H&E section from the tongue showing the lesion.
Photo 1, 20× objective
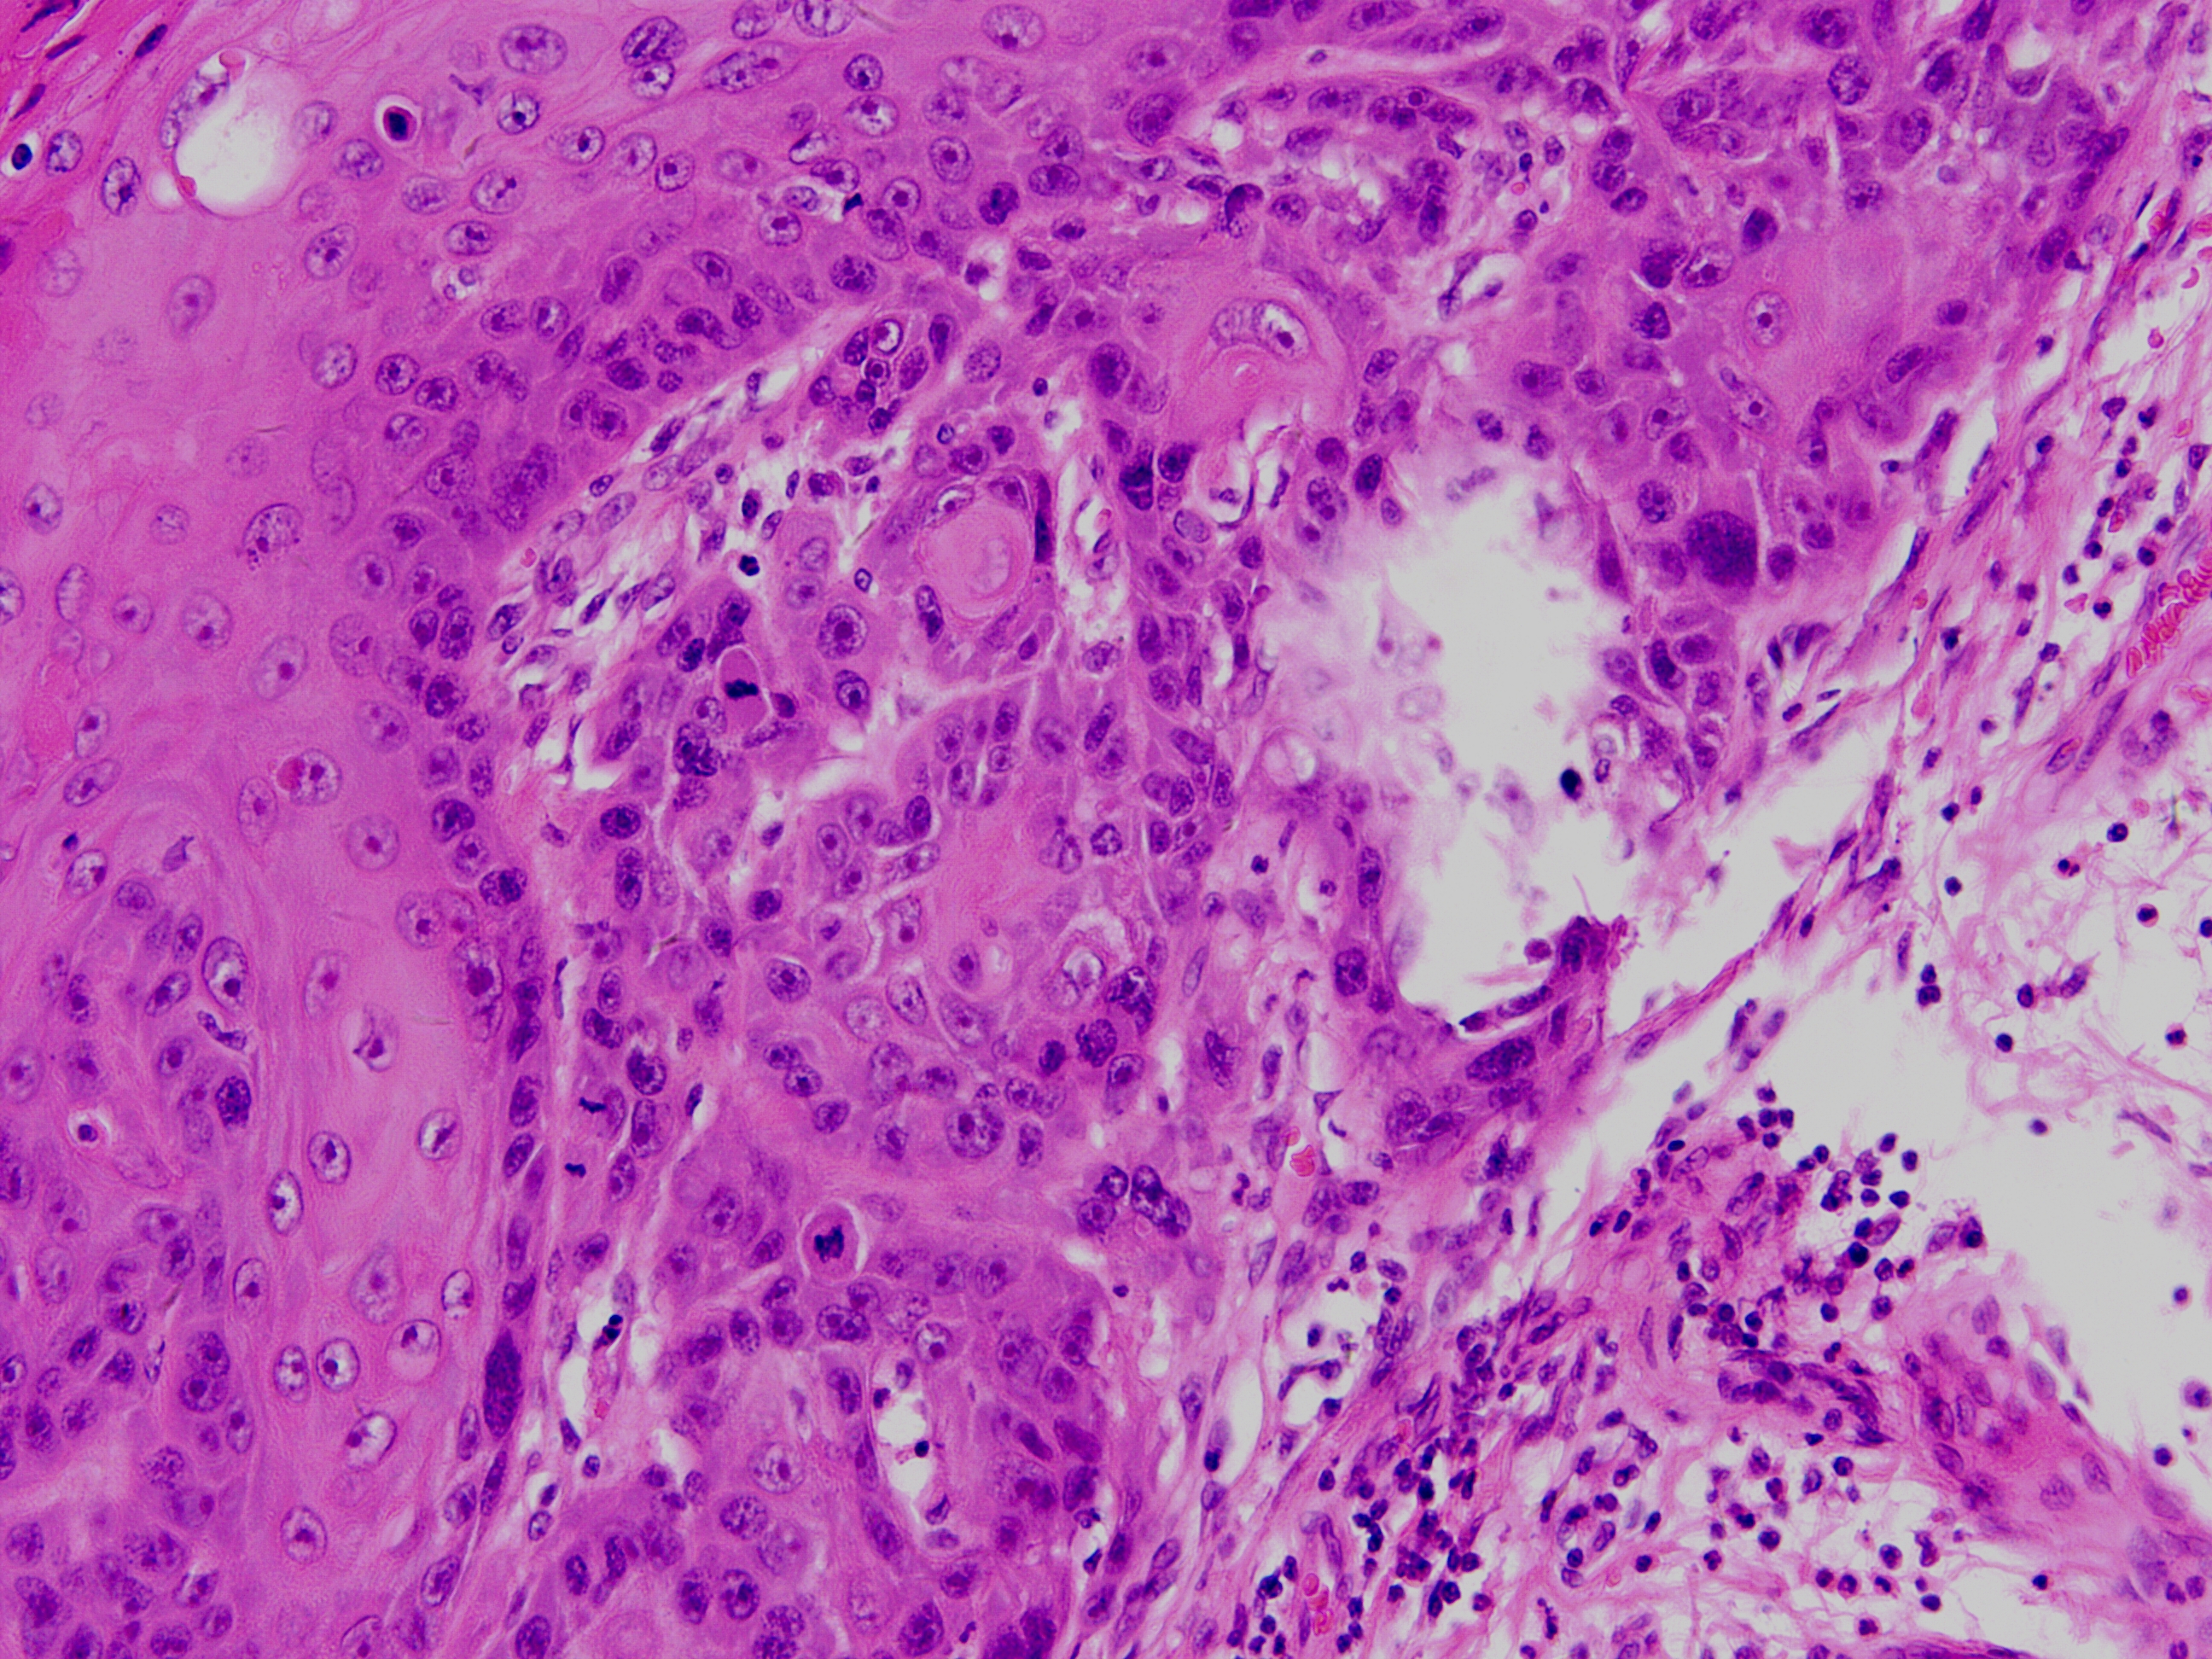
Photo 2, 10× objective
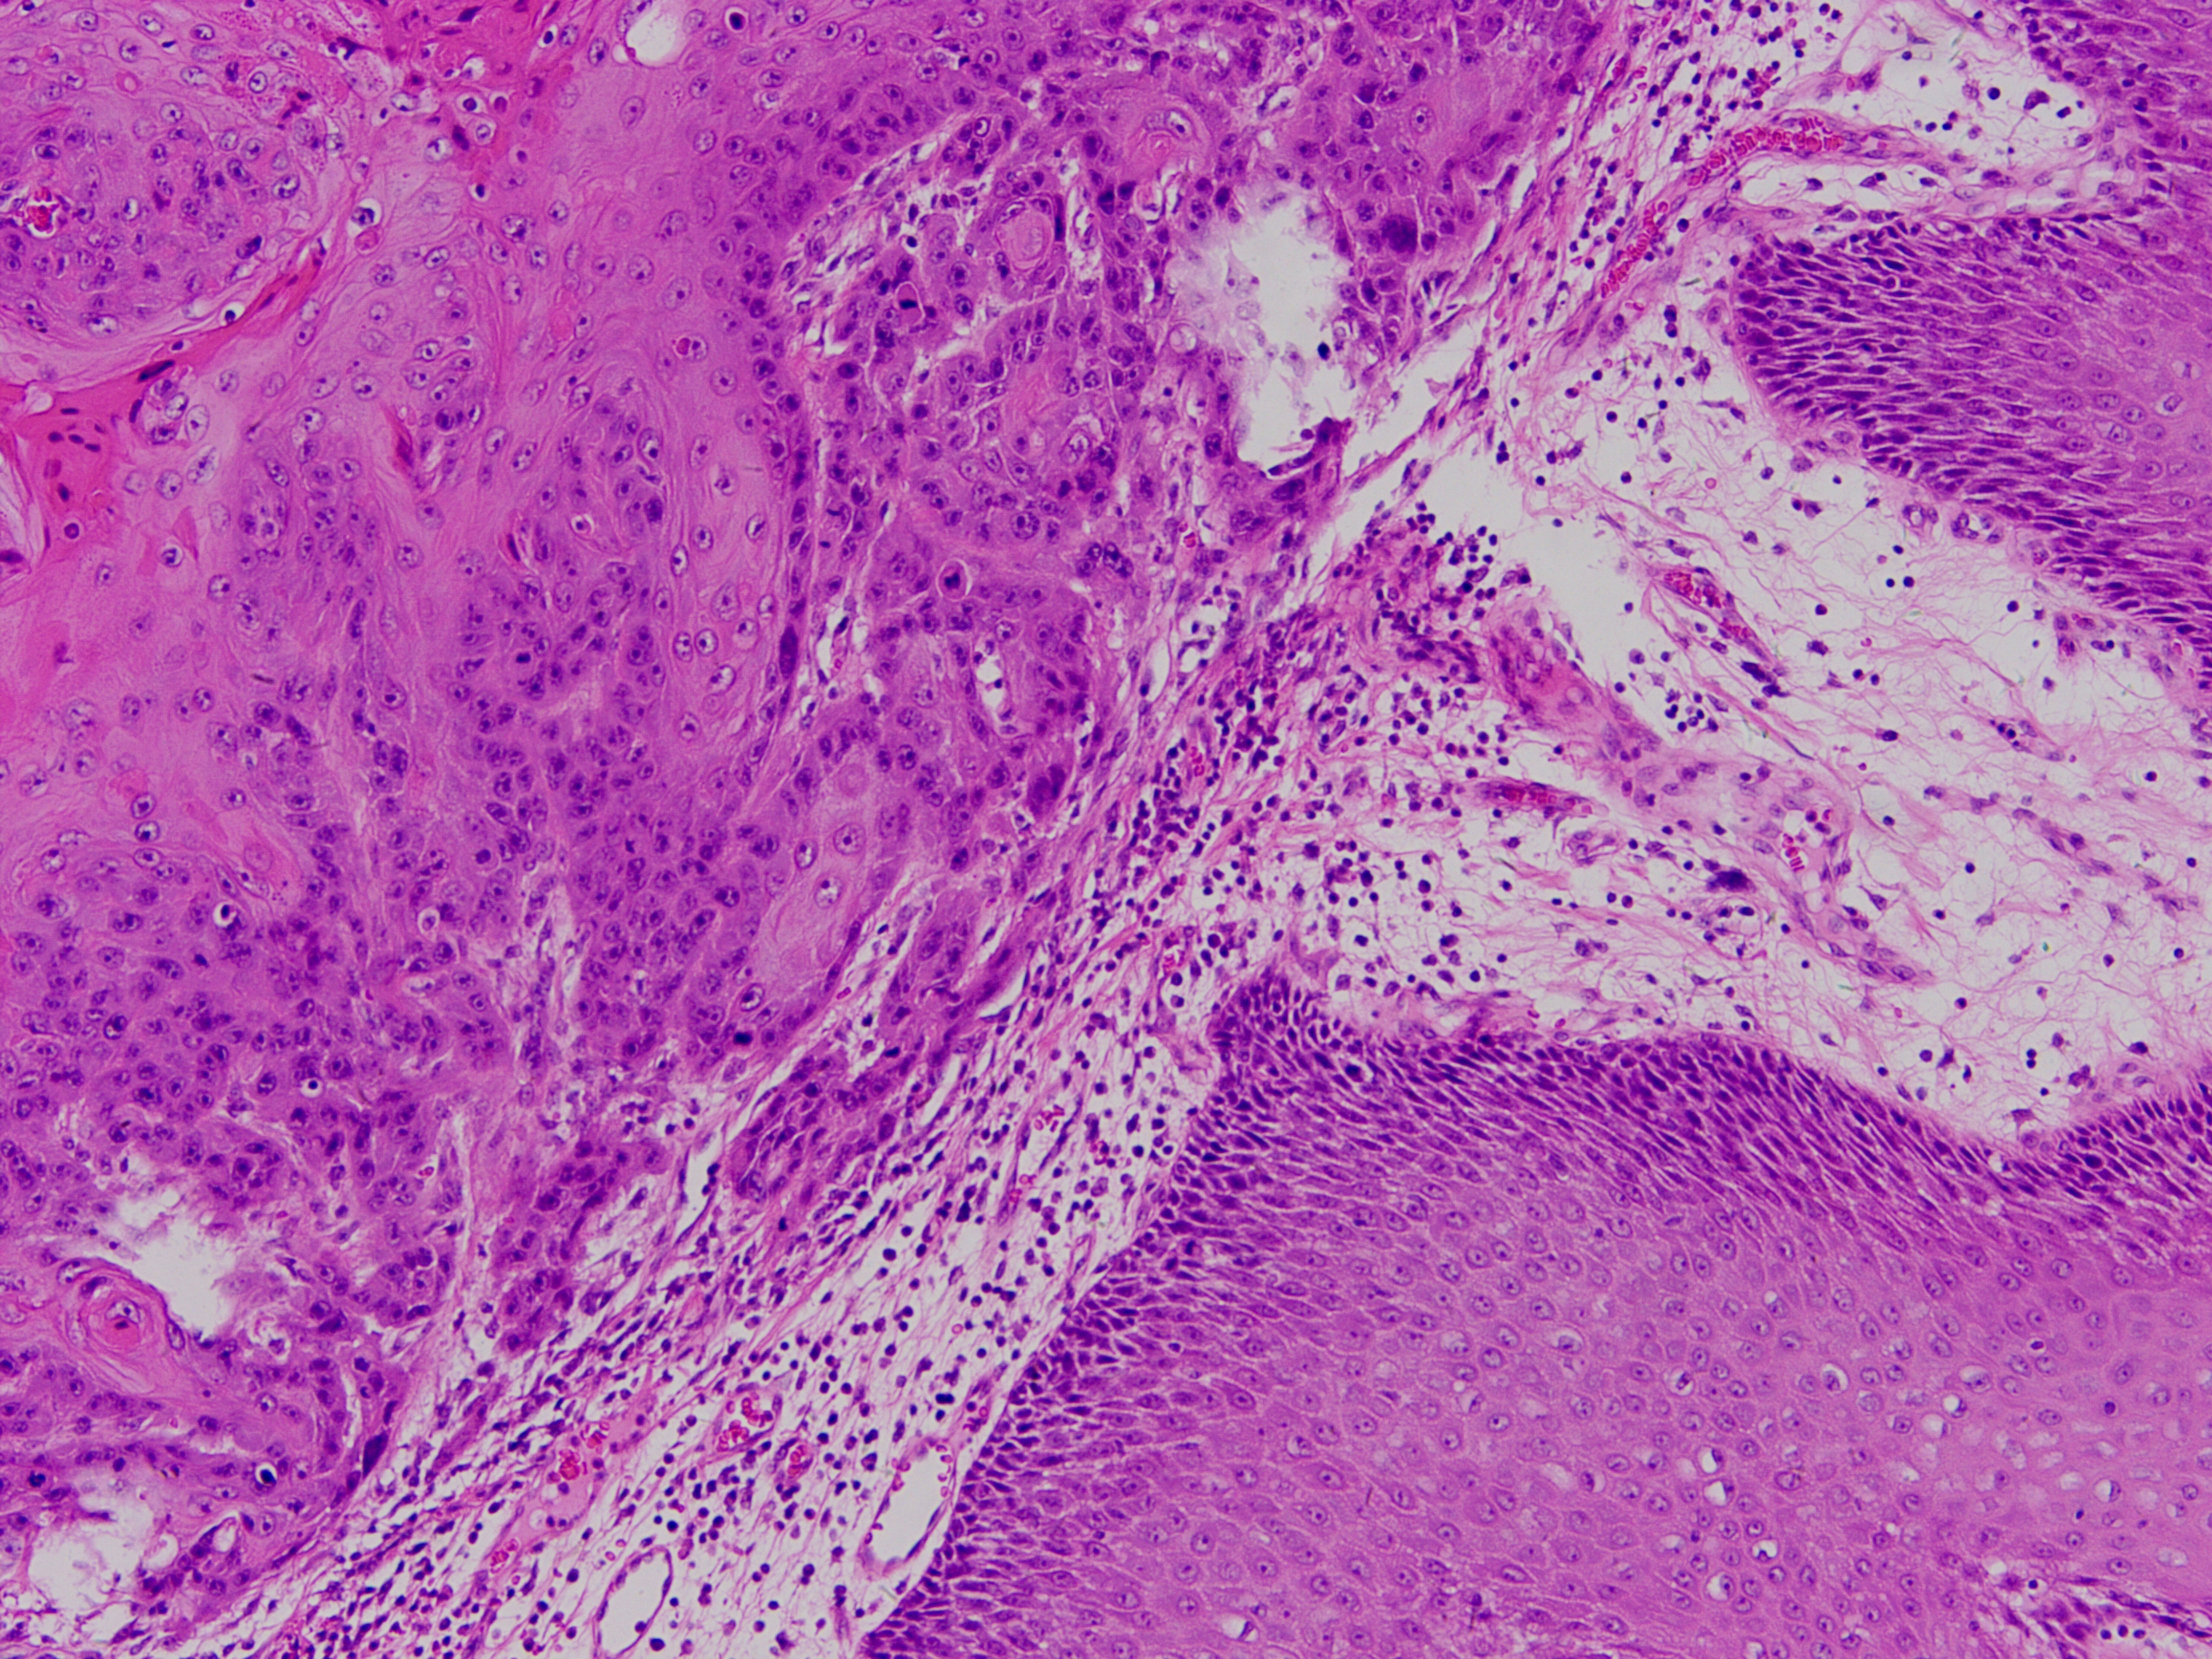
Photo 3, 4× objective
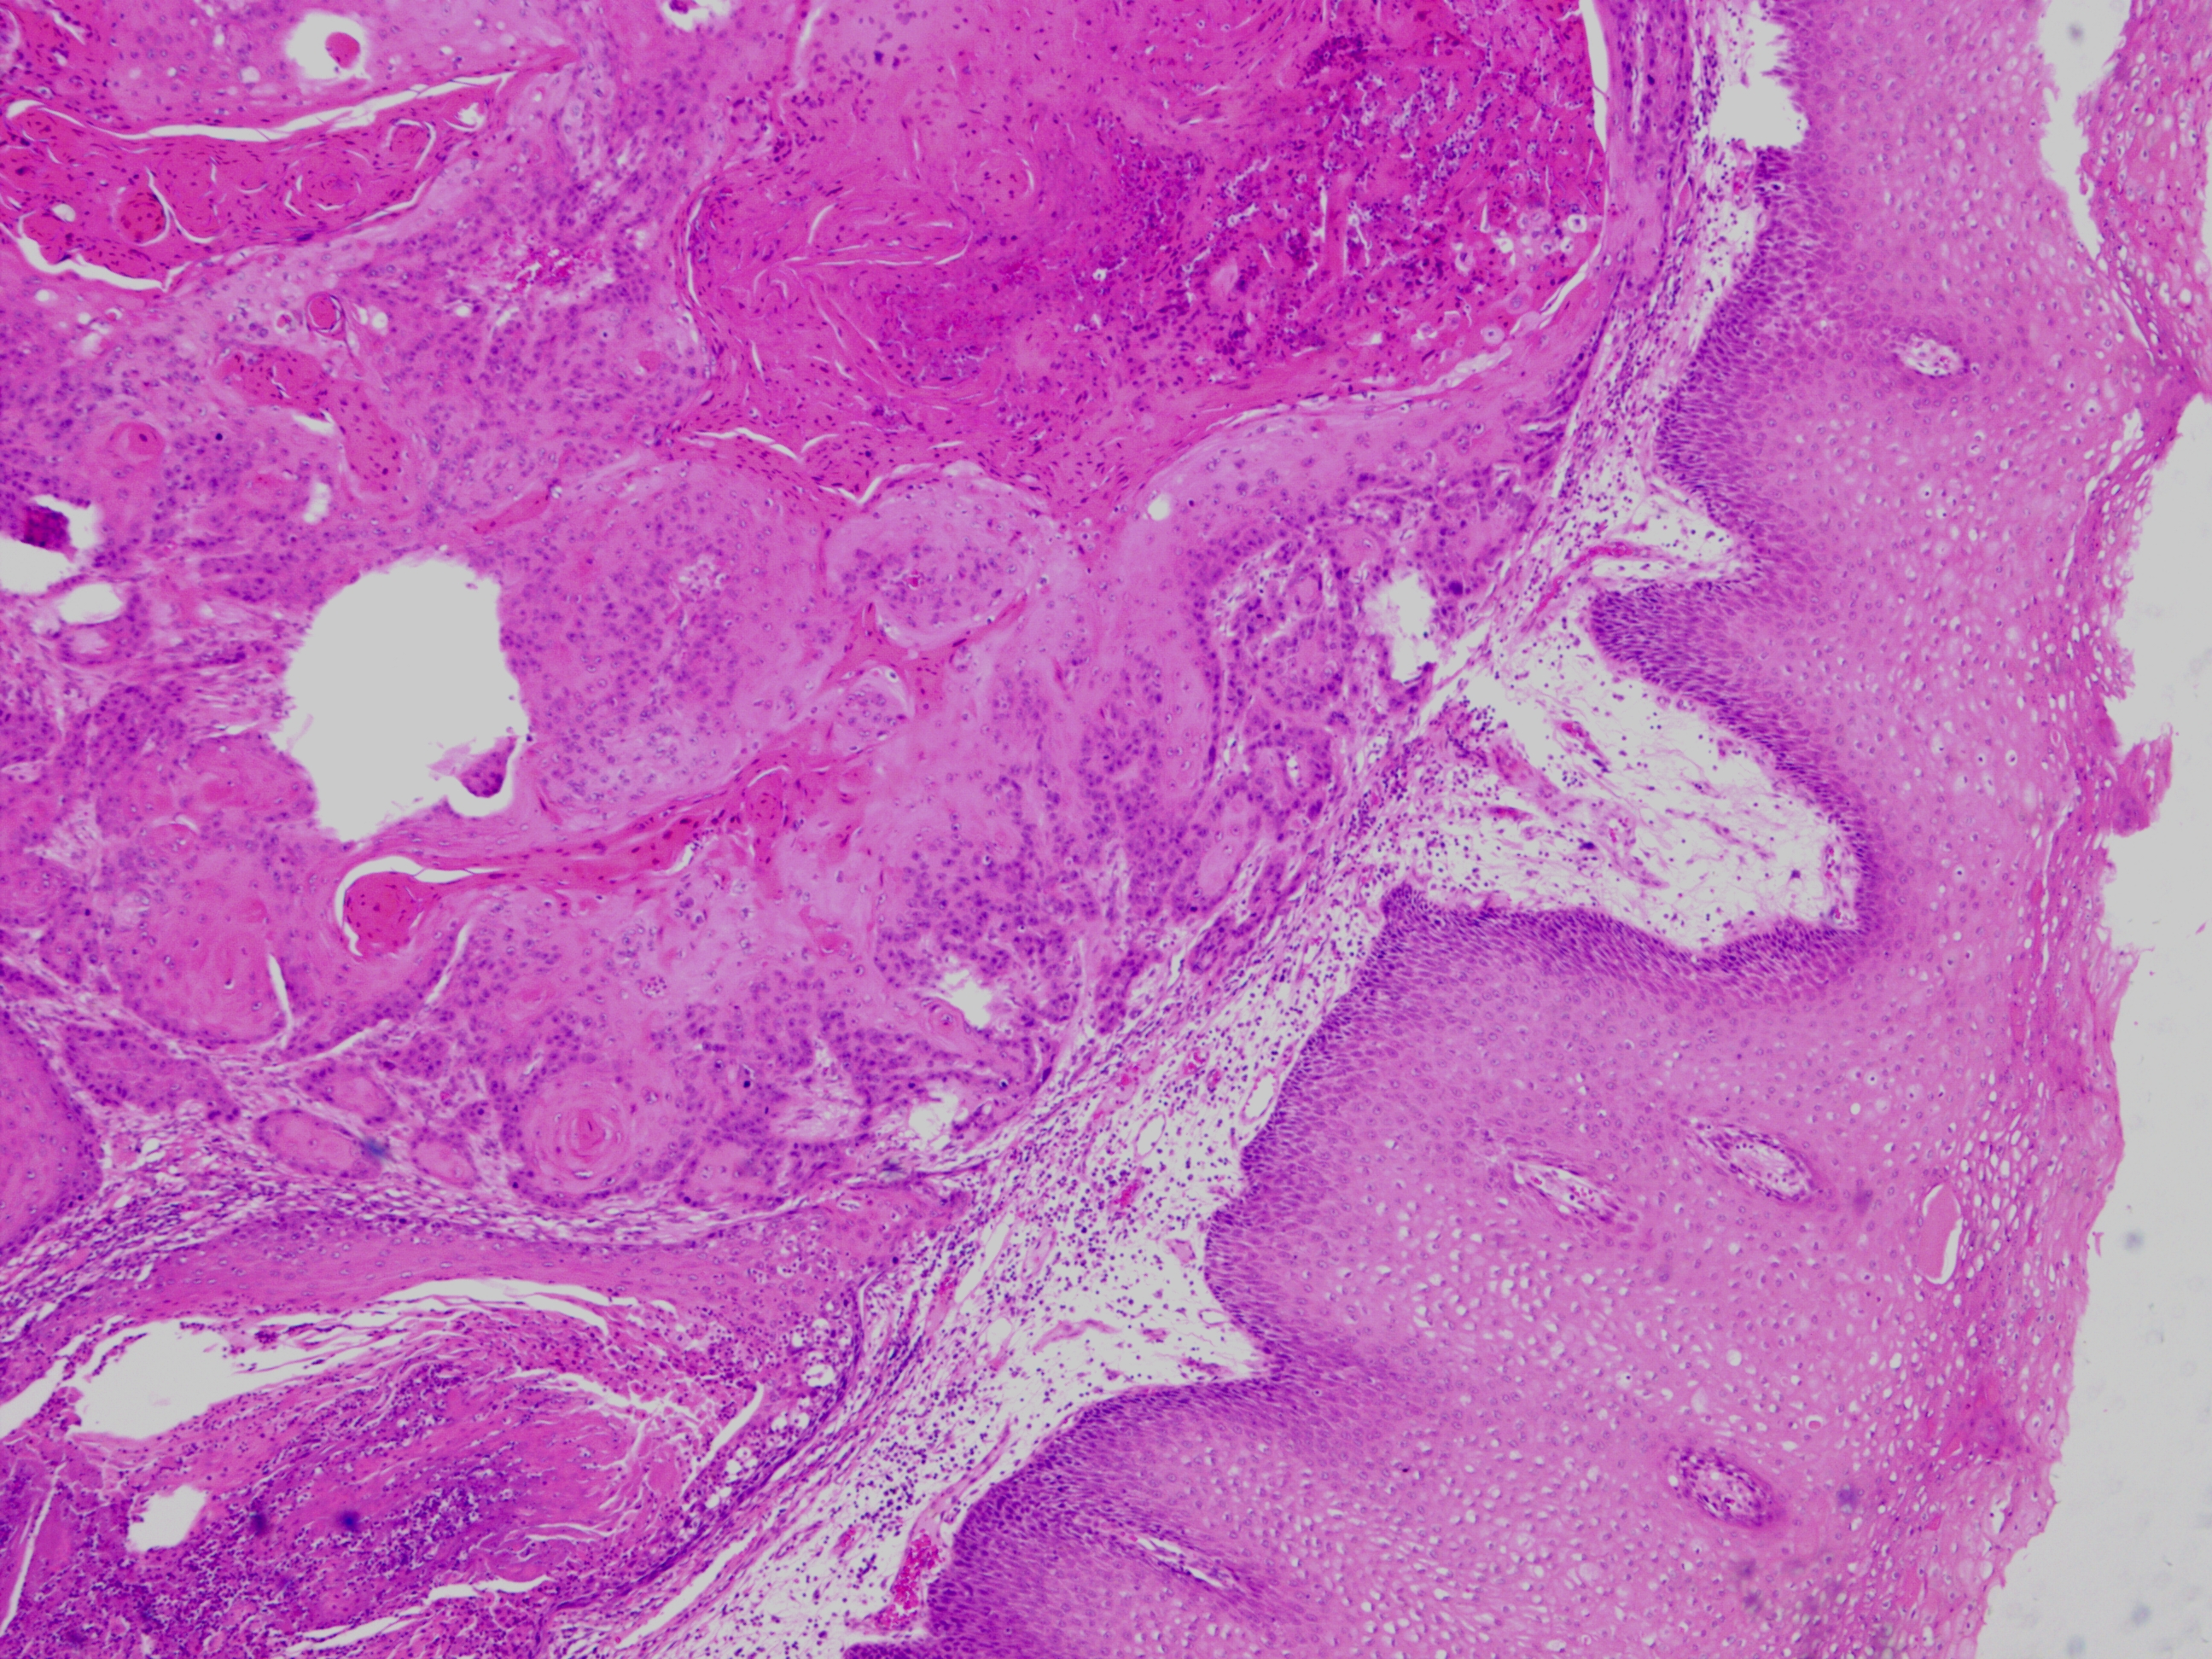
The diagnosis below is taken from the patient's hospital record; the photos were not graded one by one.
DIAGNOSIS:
Squamous cell carcinoma (SCC), moderately differentiated.